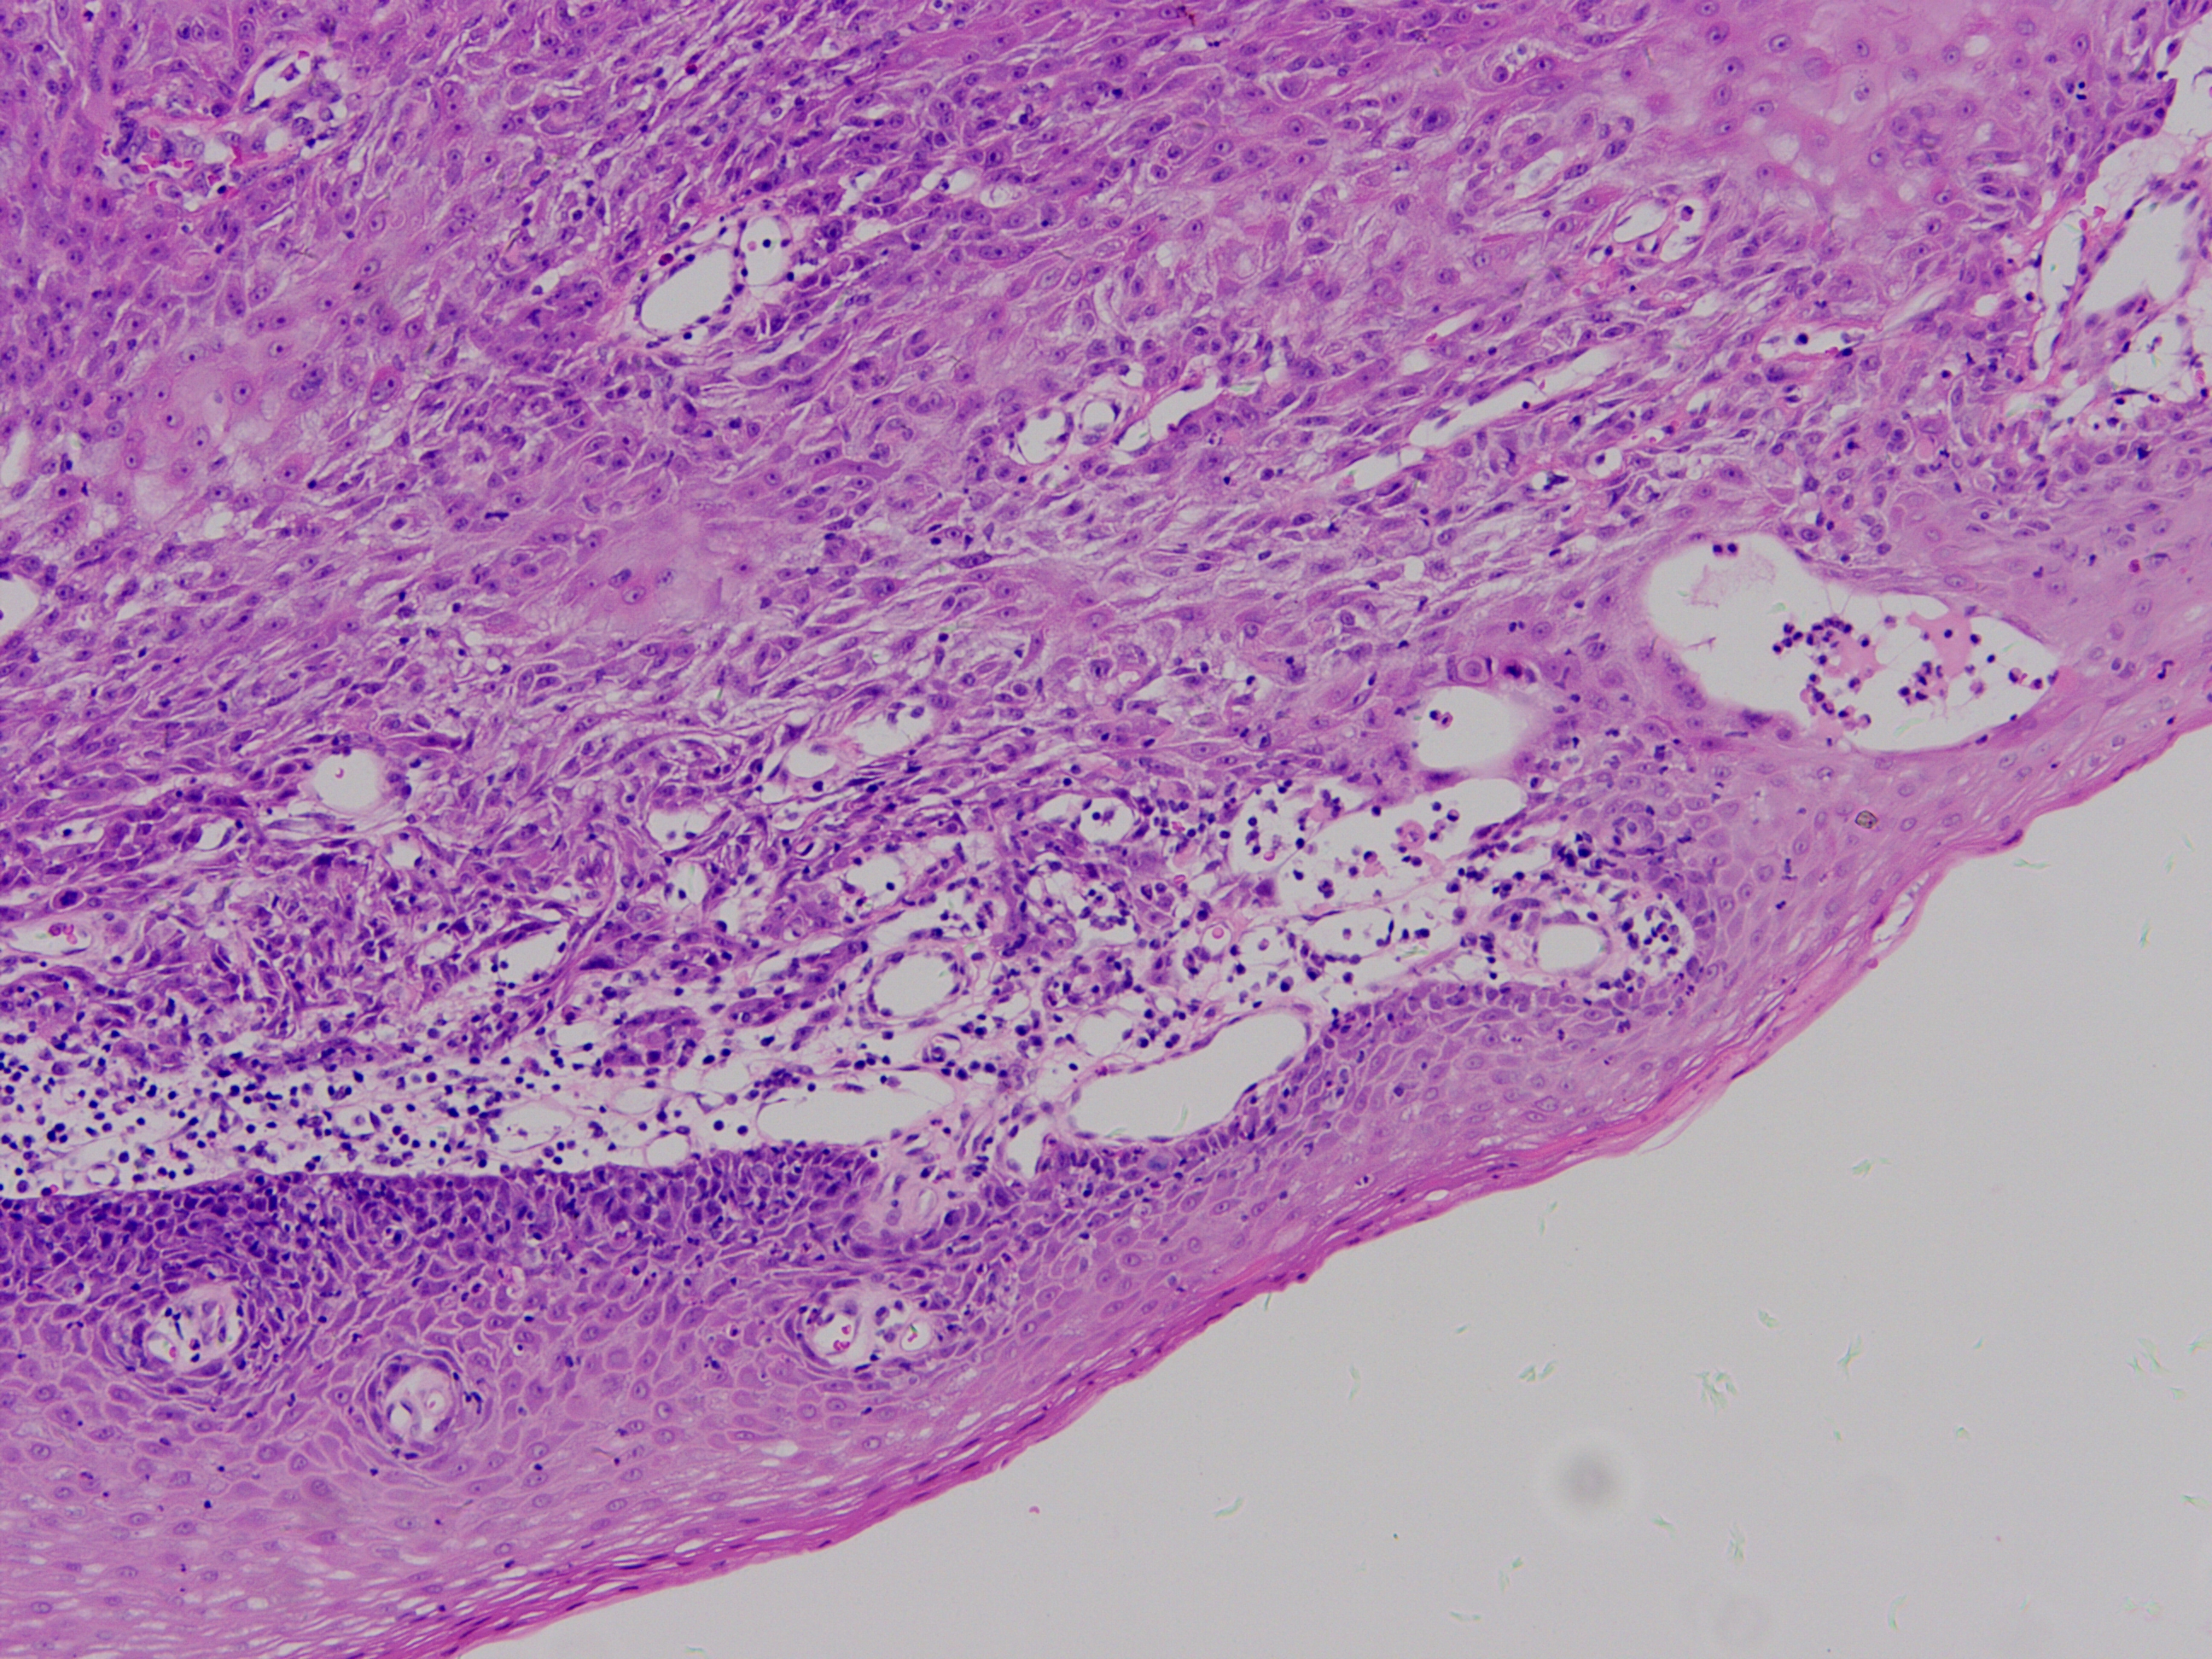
Figure 1. H&E, original magnification x100.
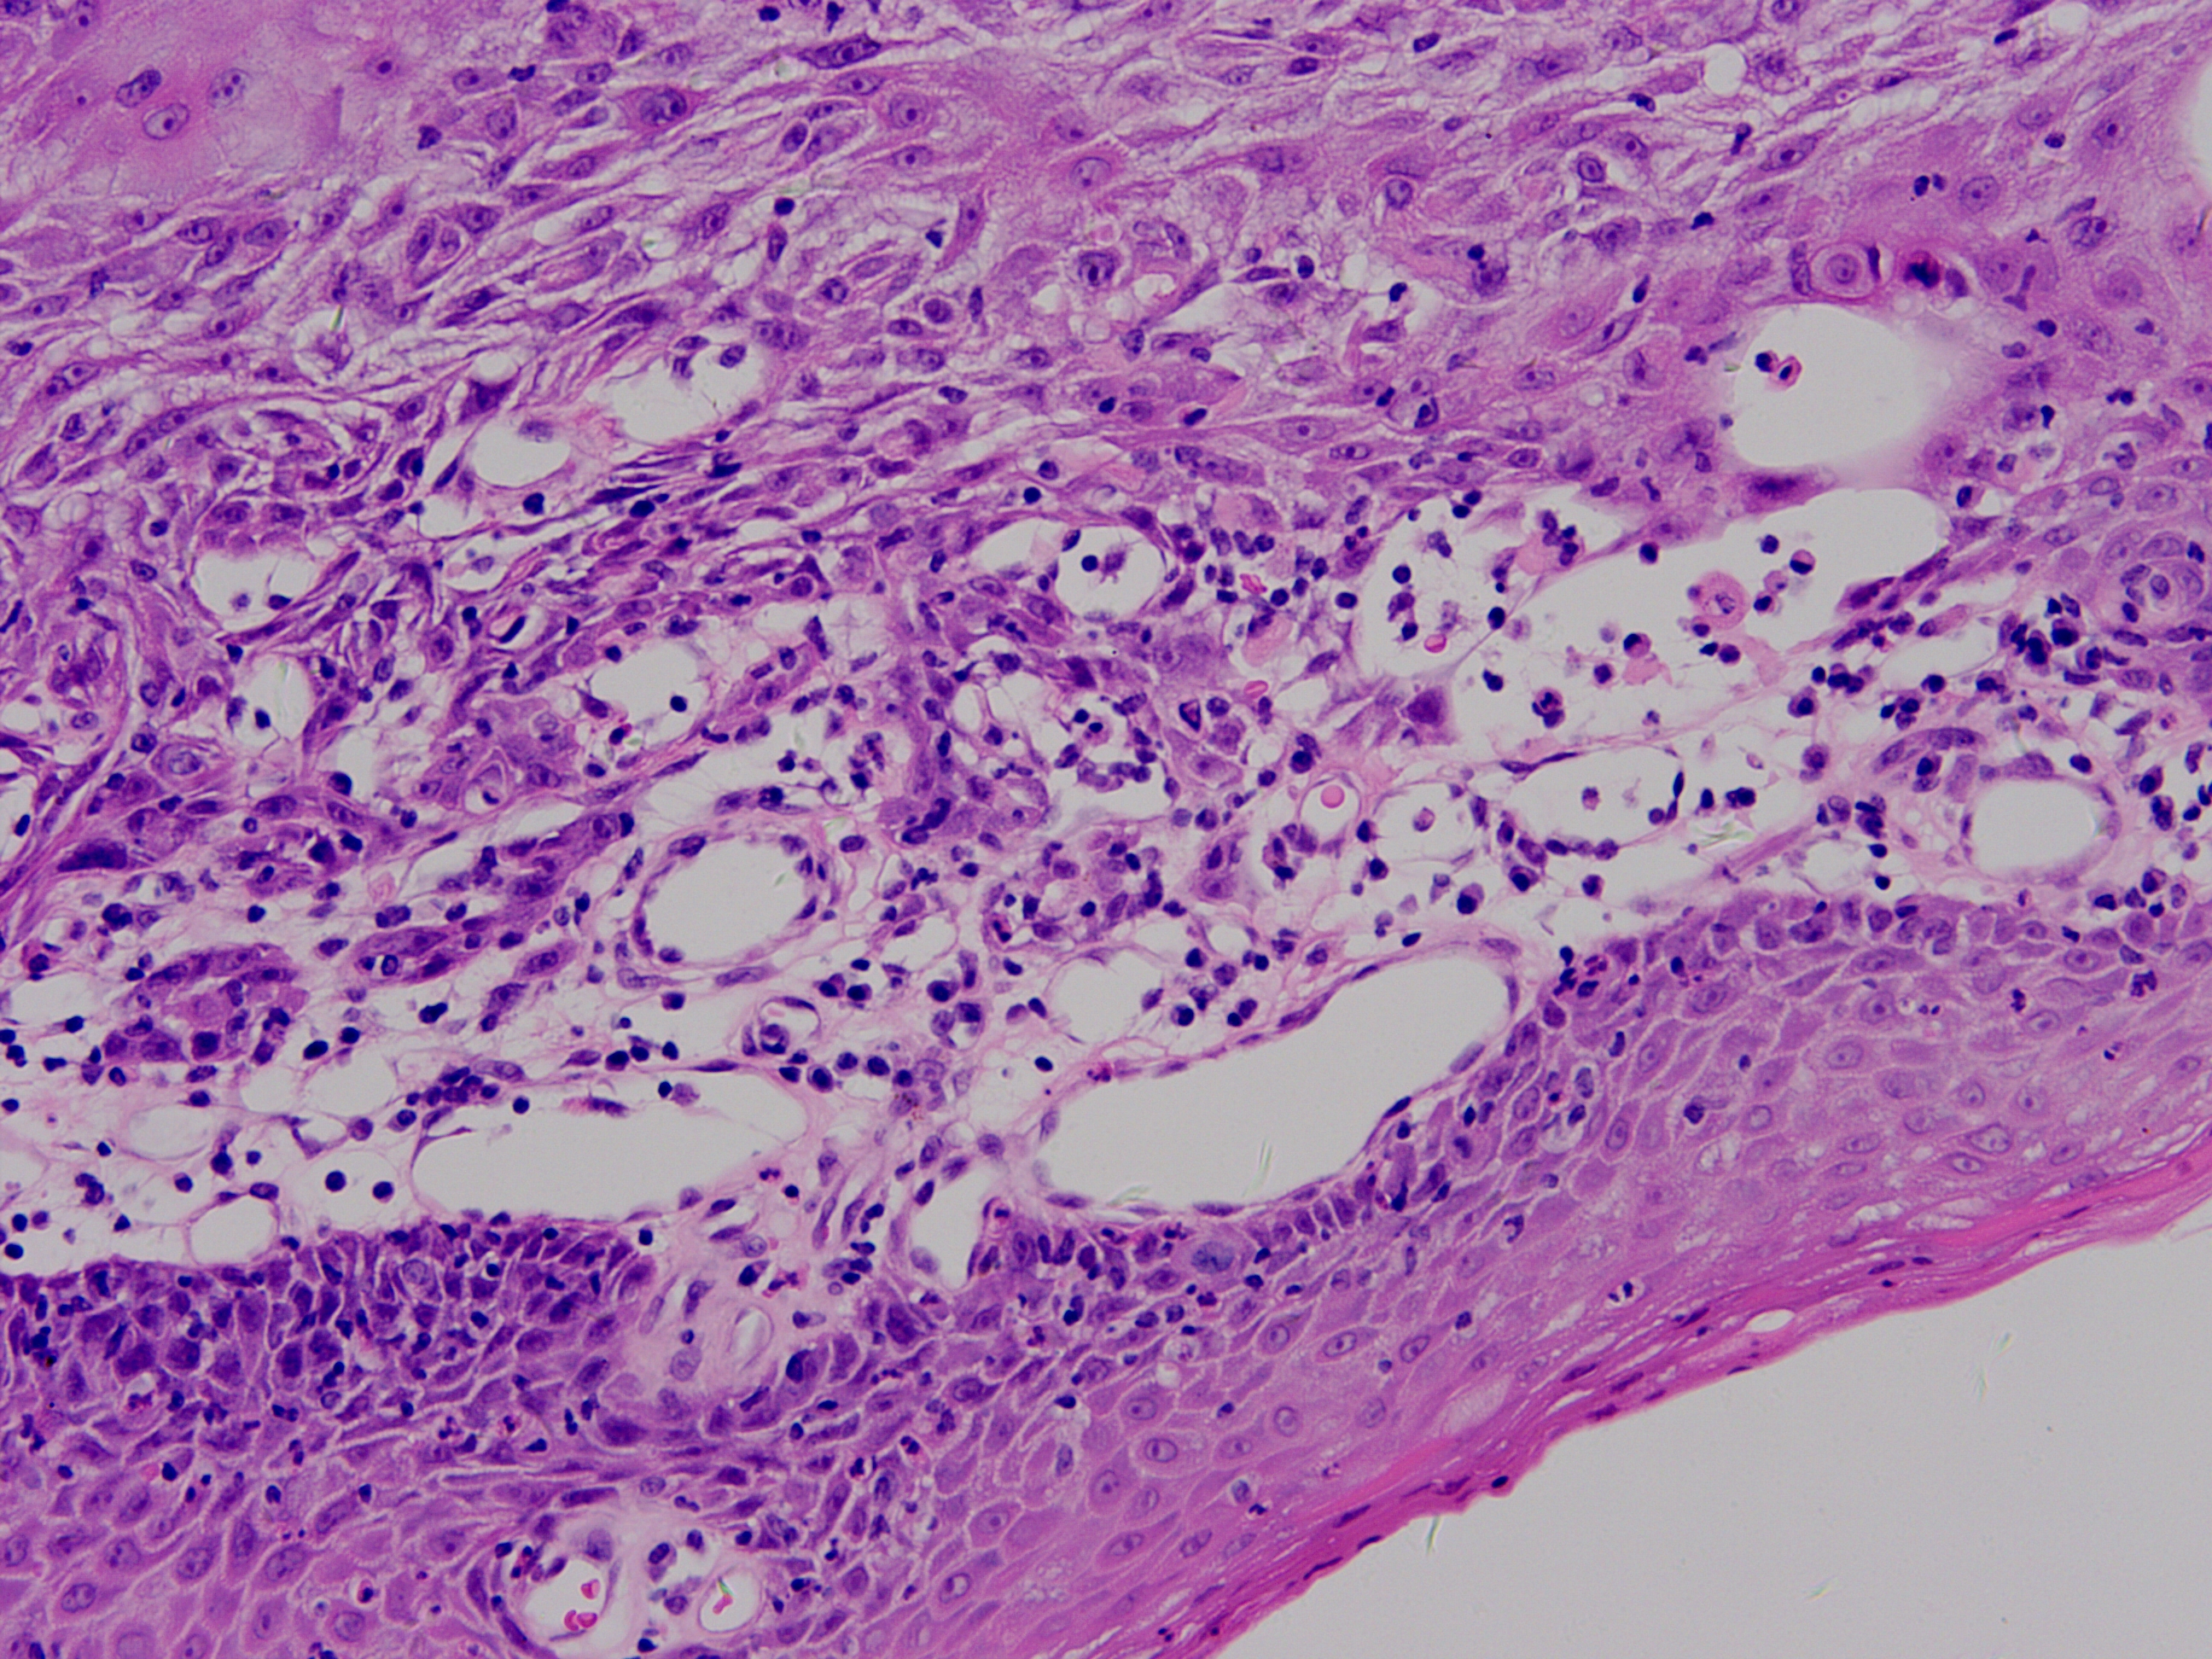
Figure 2. H&E, original magnification x200.
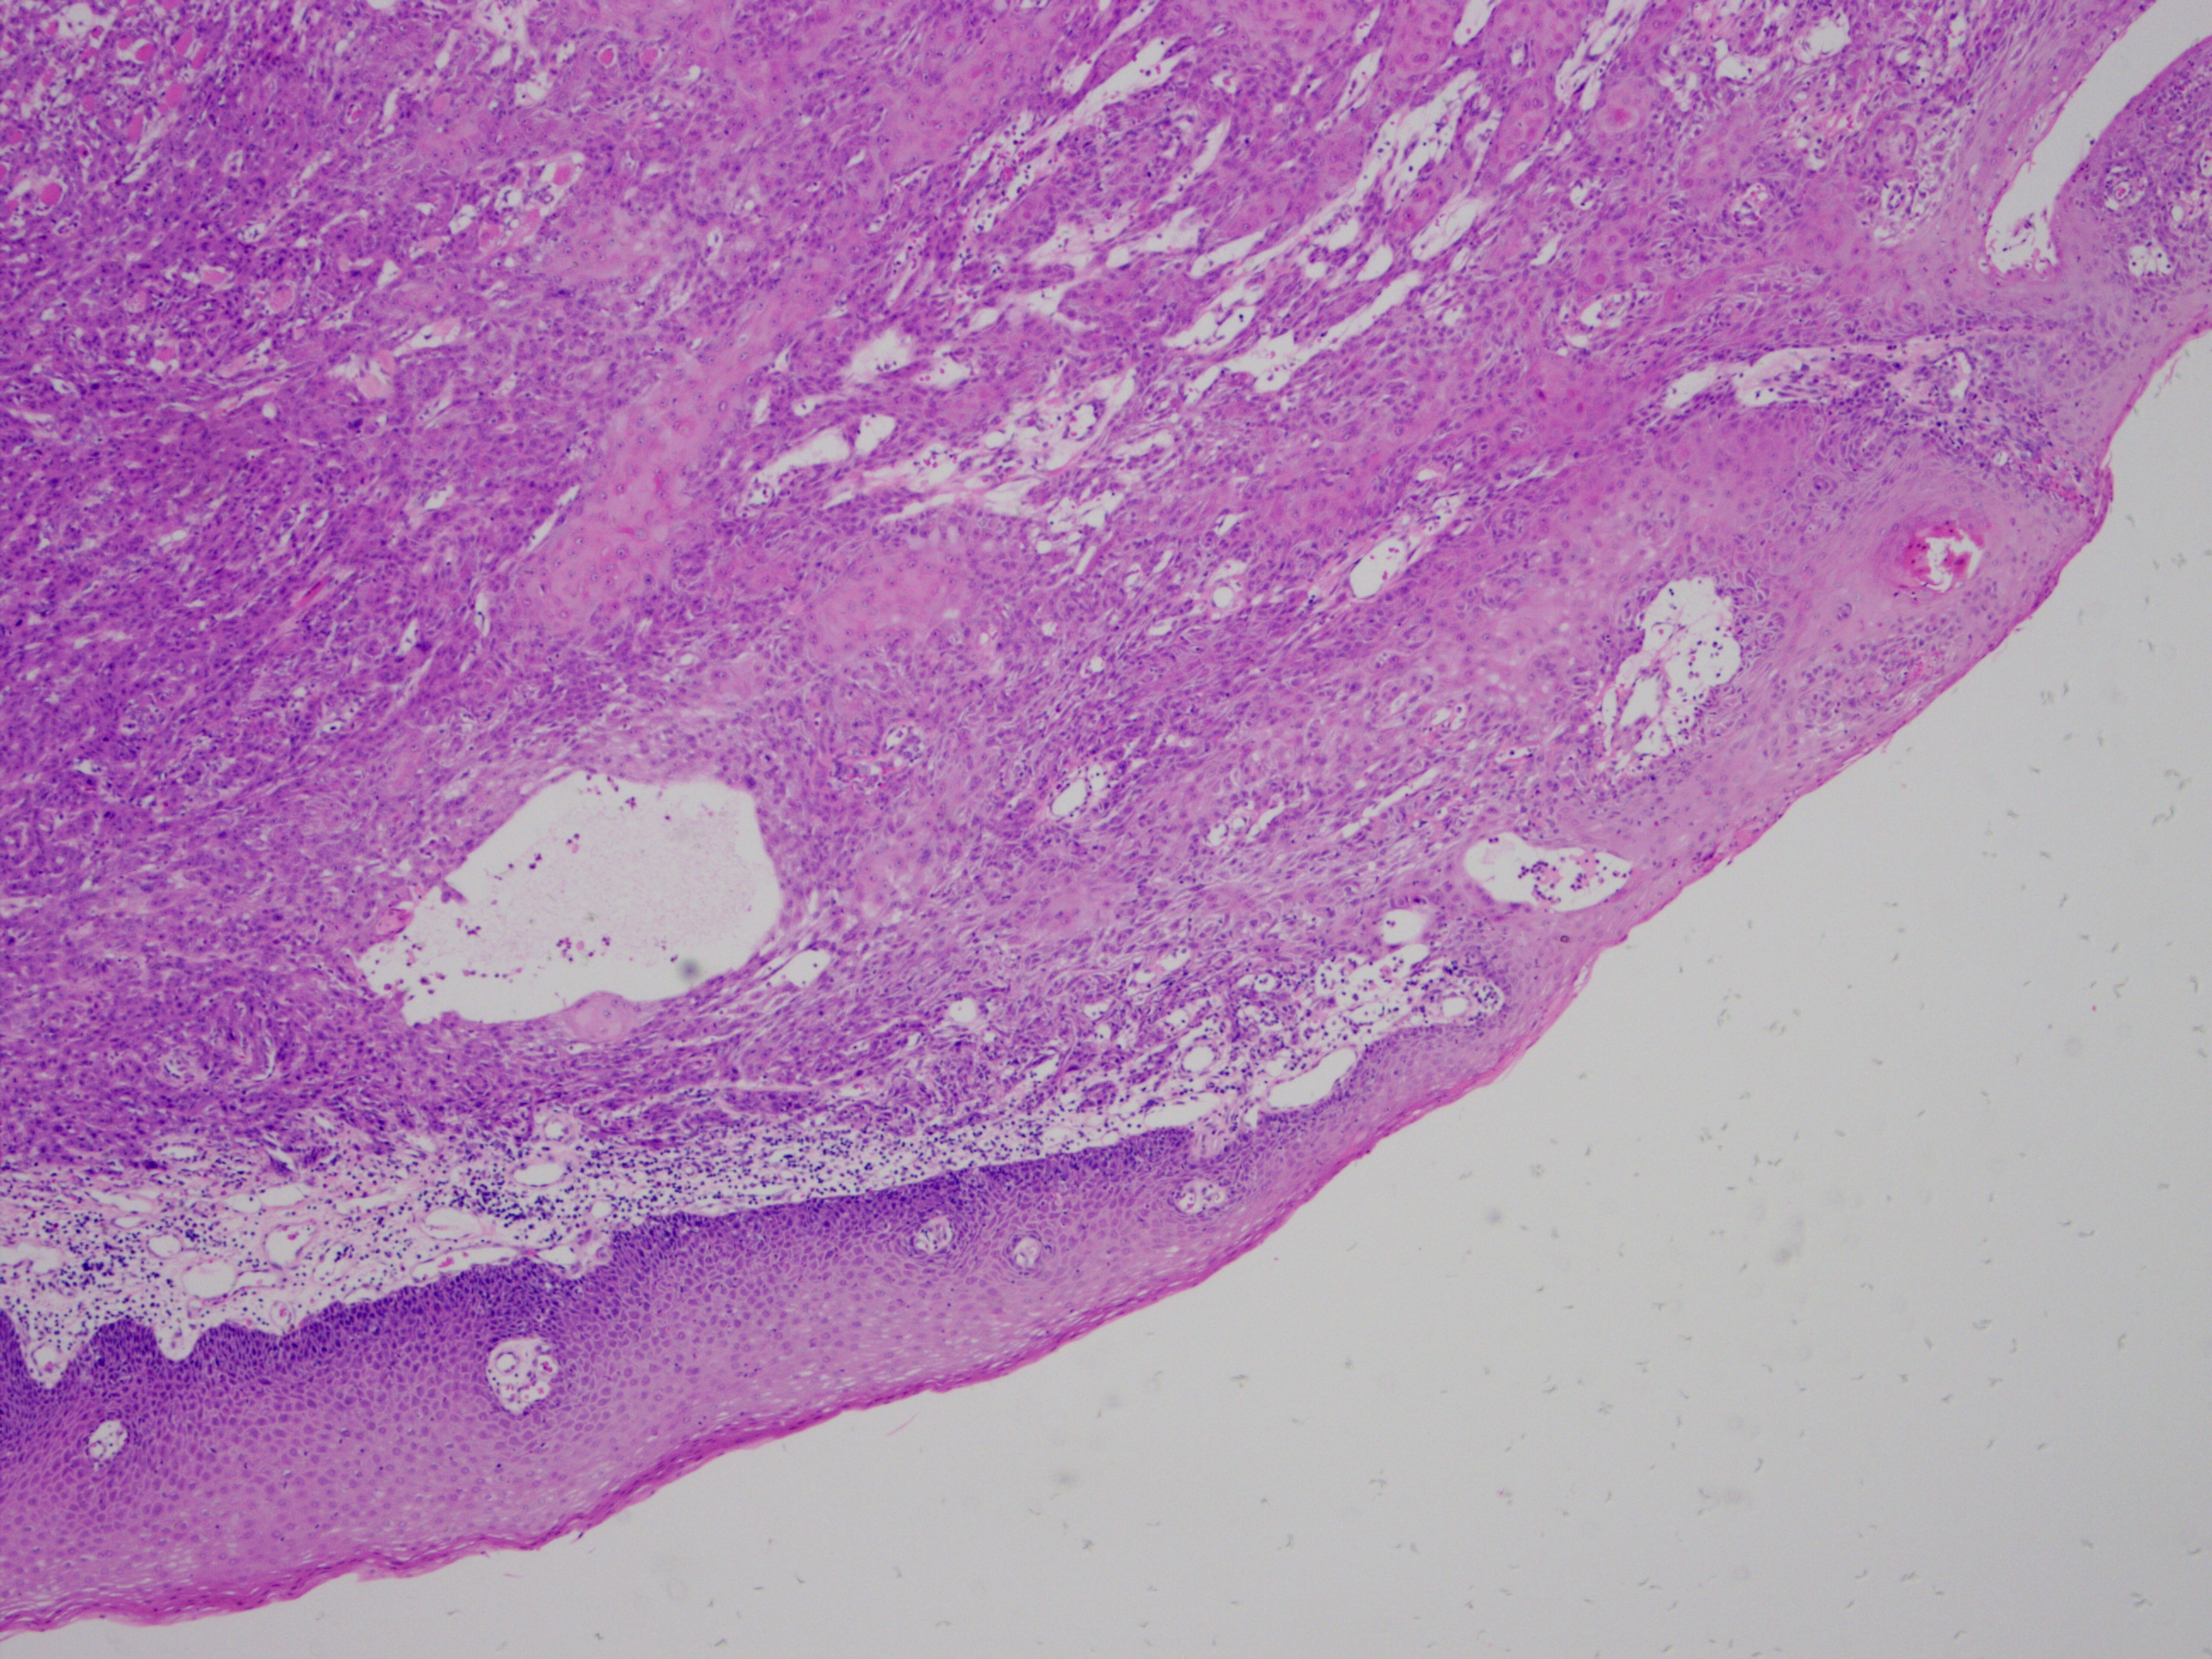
Figure 3. H&E, original magnification x40.
Paraffin section from the tongue, H&E: three microscope photos from the tumor.
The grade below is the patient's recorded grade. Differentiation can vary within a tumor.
Diagnosis: squamous cell carcinoma
Differentiation: moderately differentiated